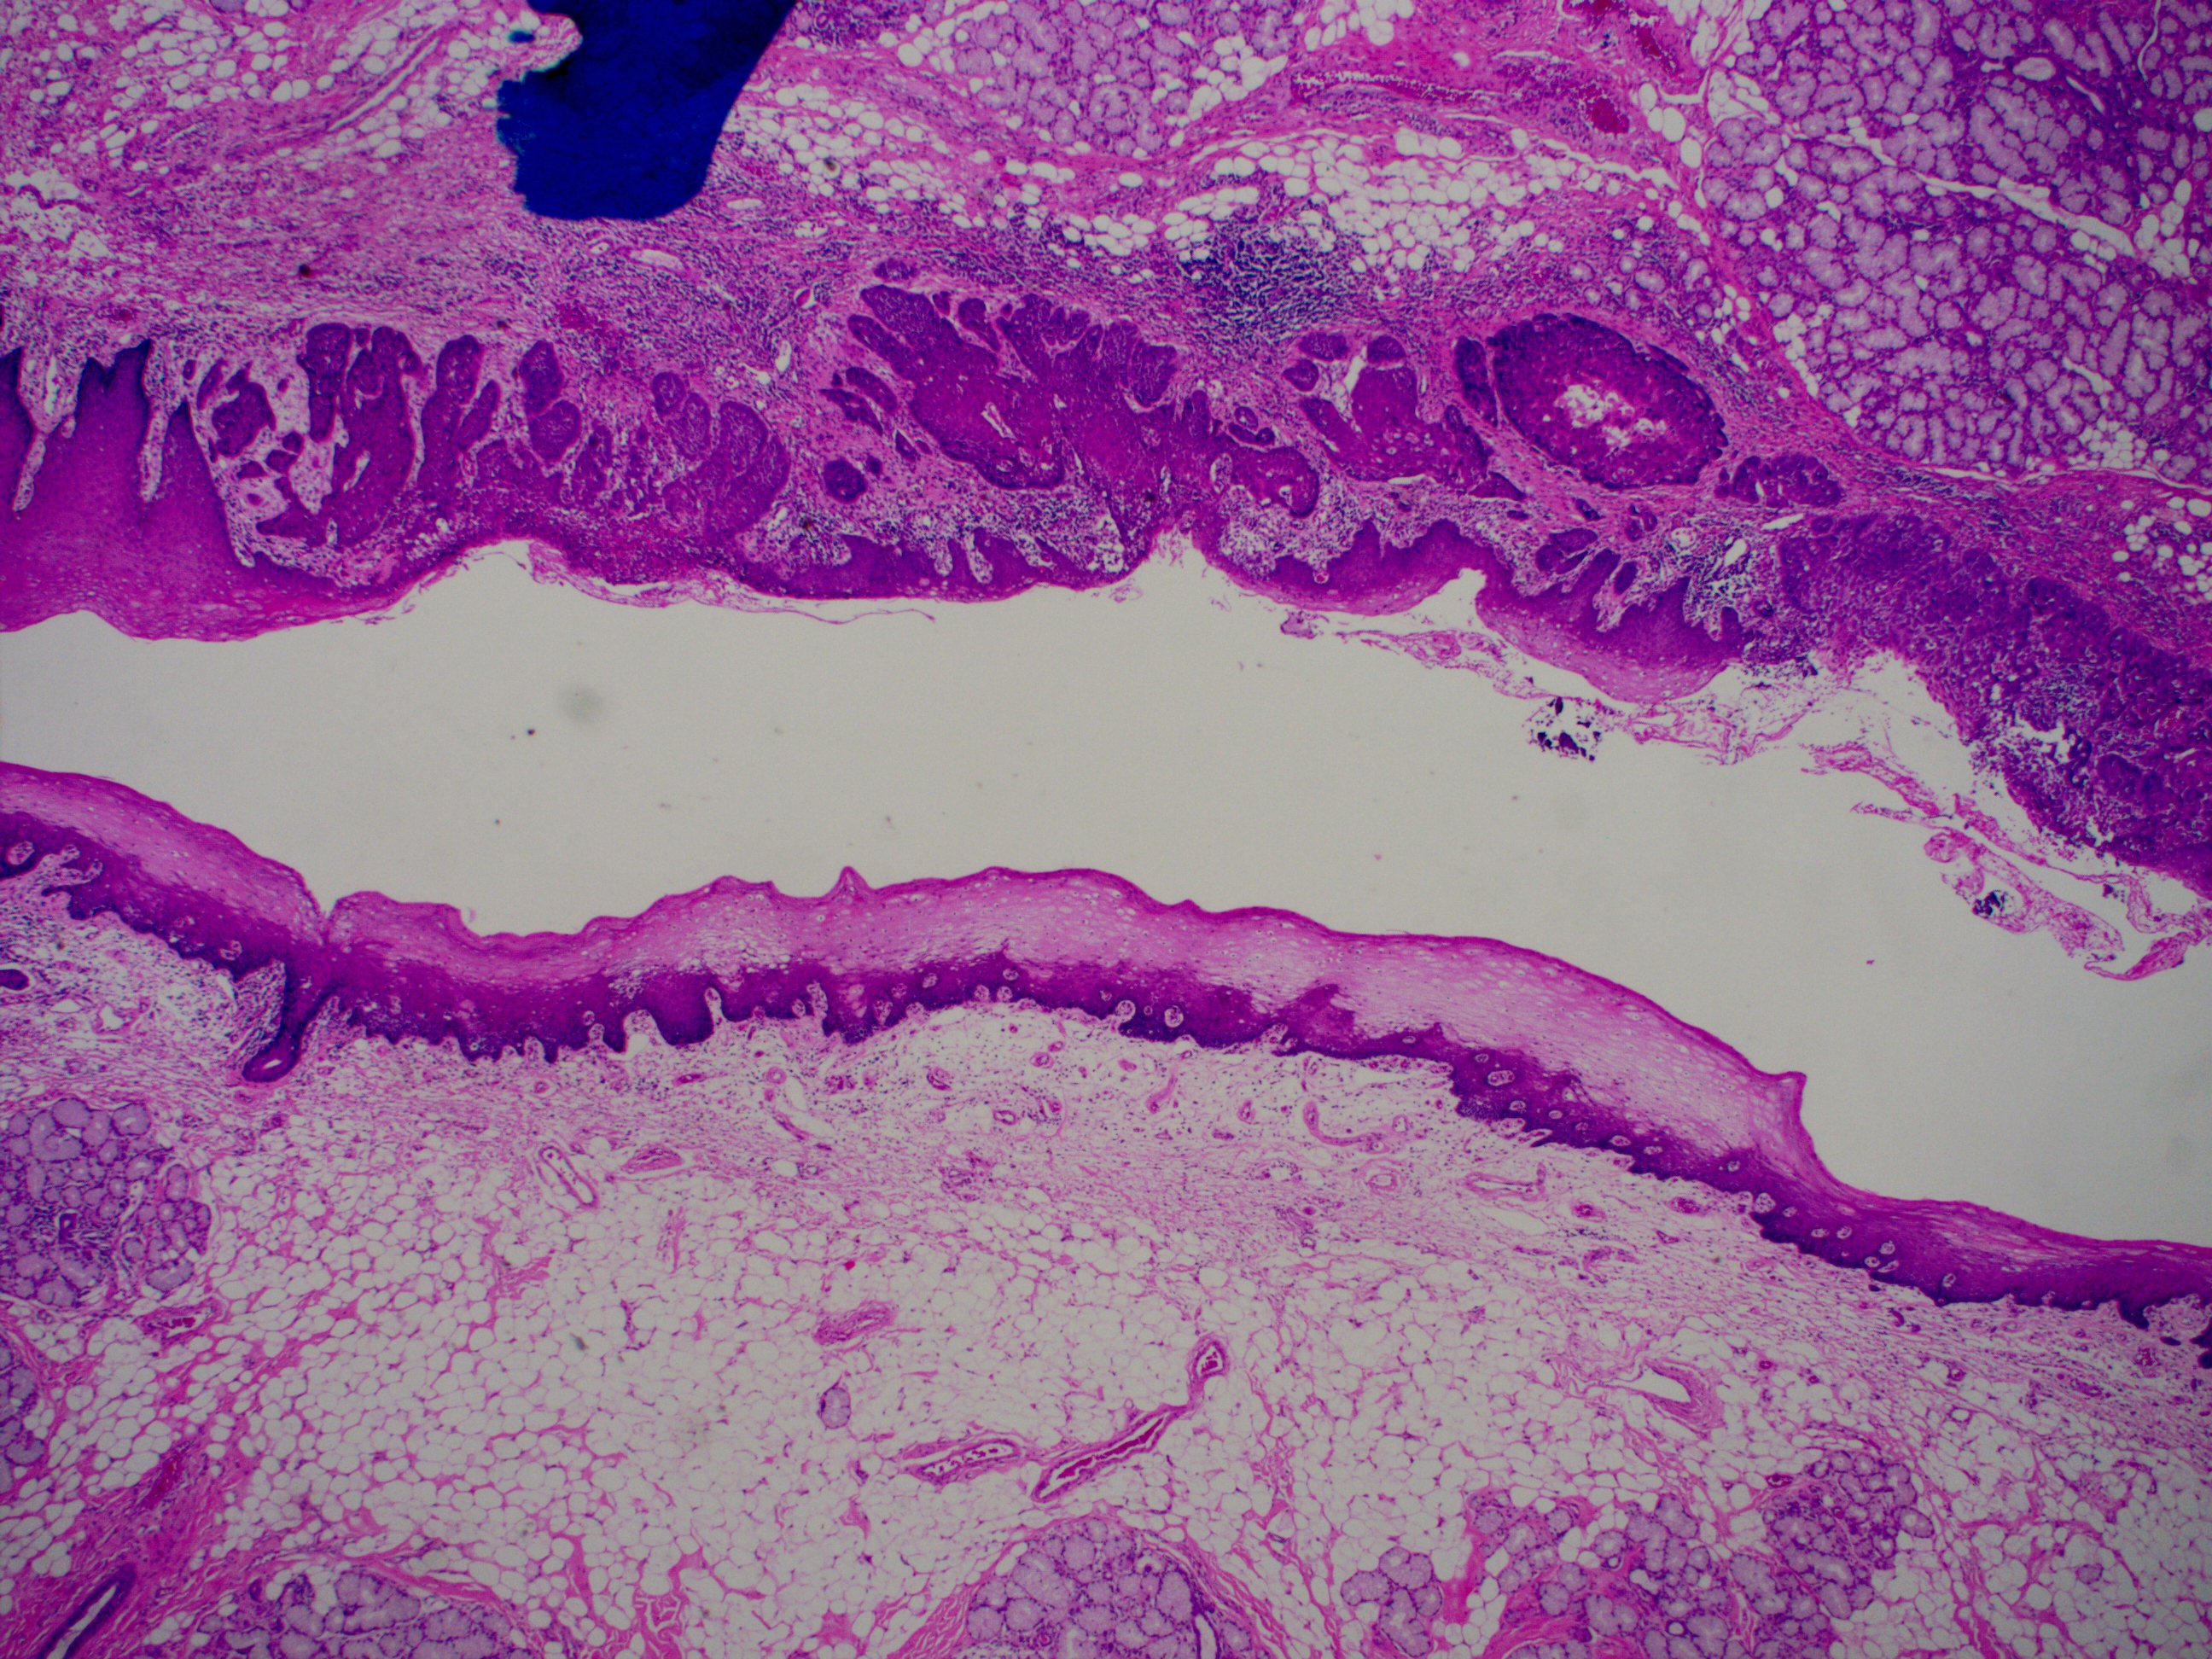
View 1: total magnification 20×.
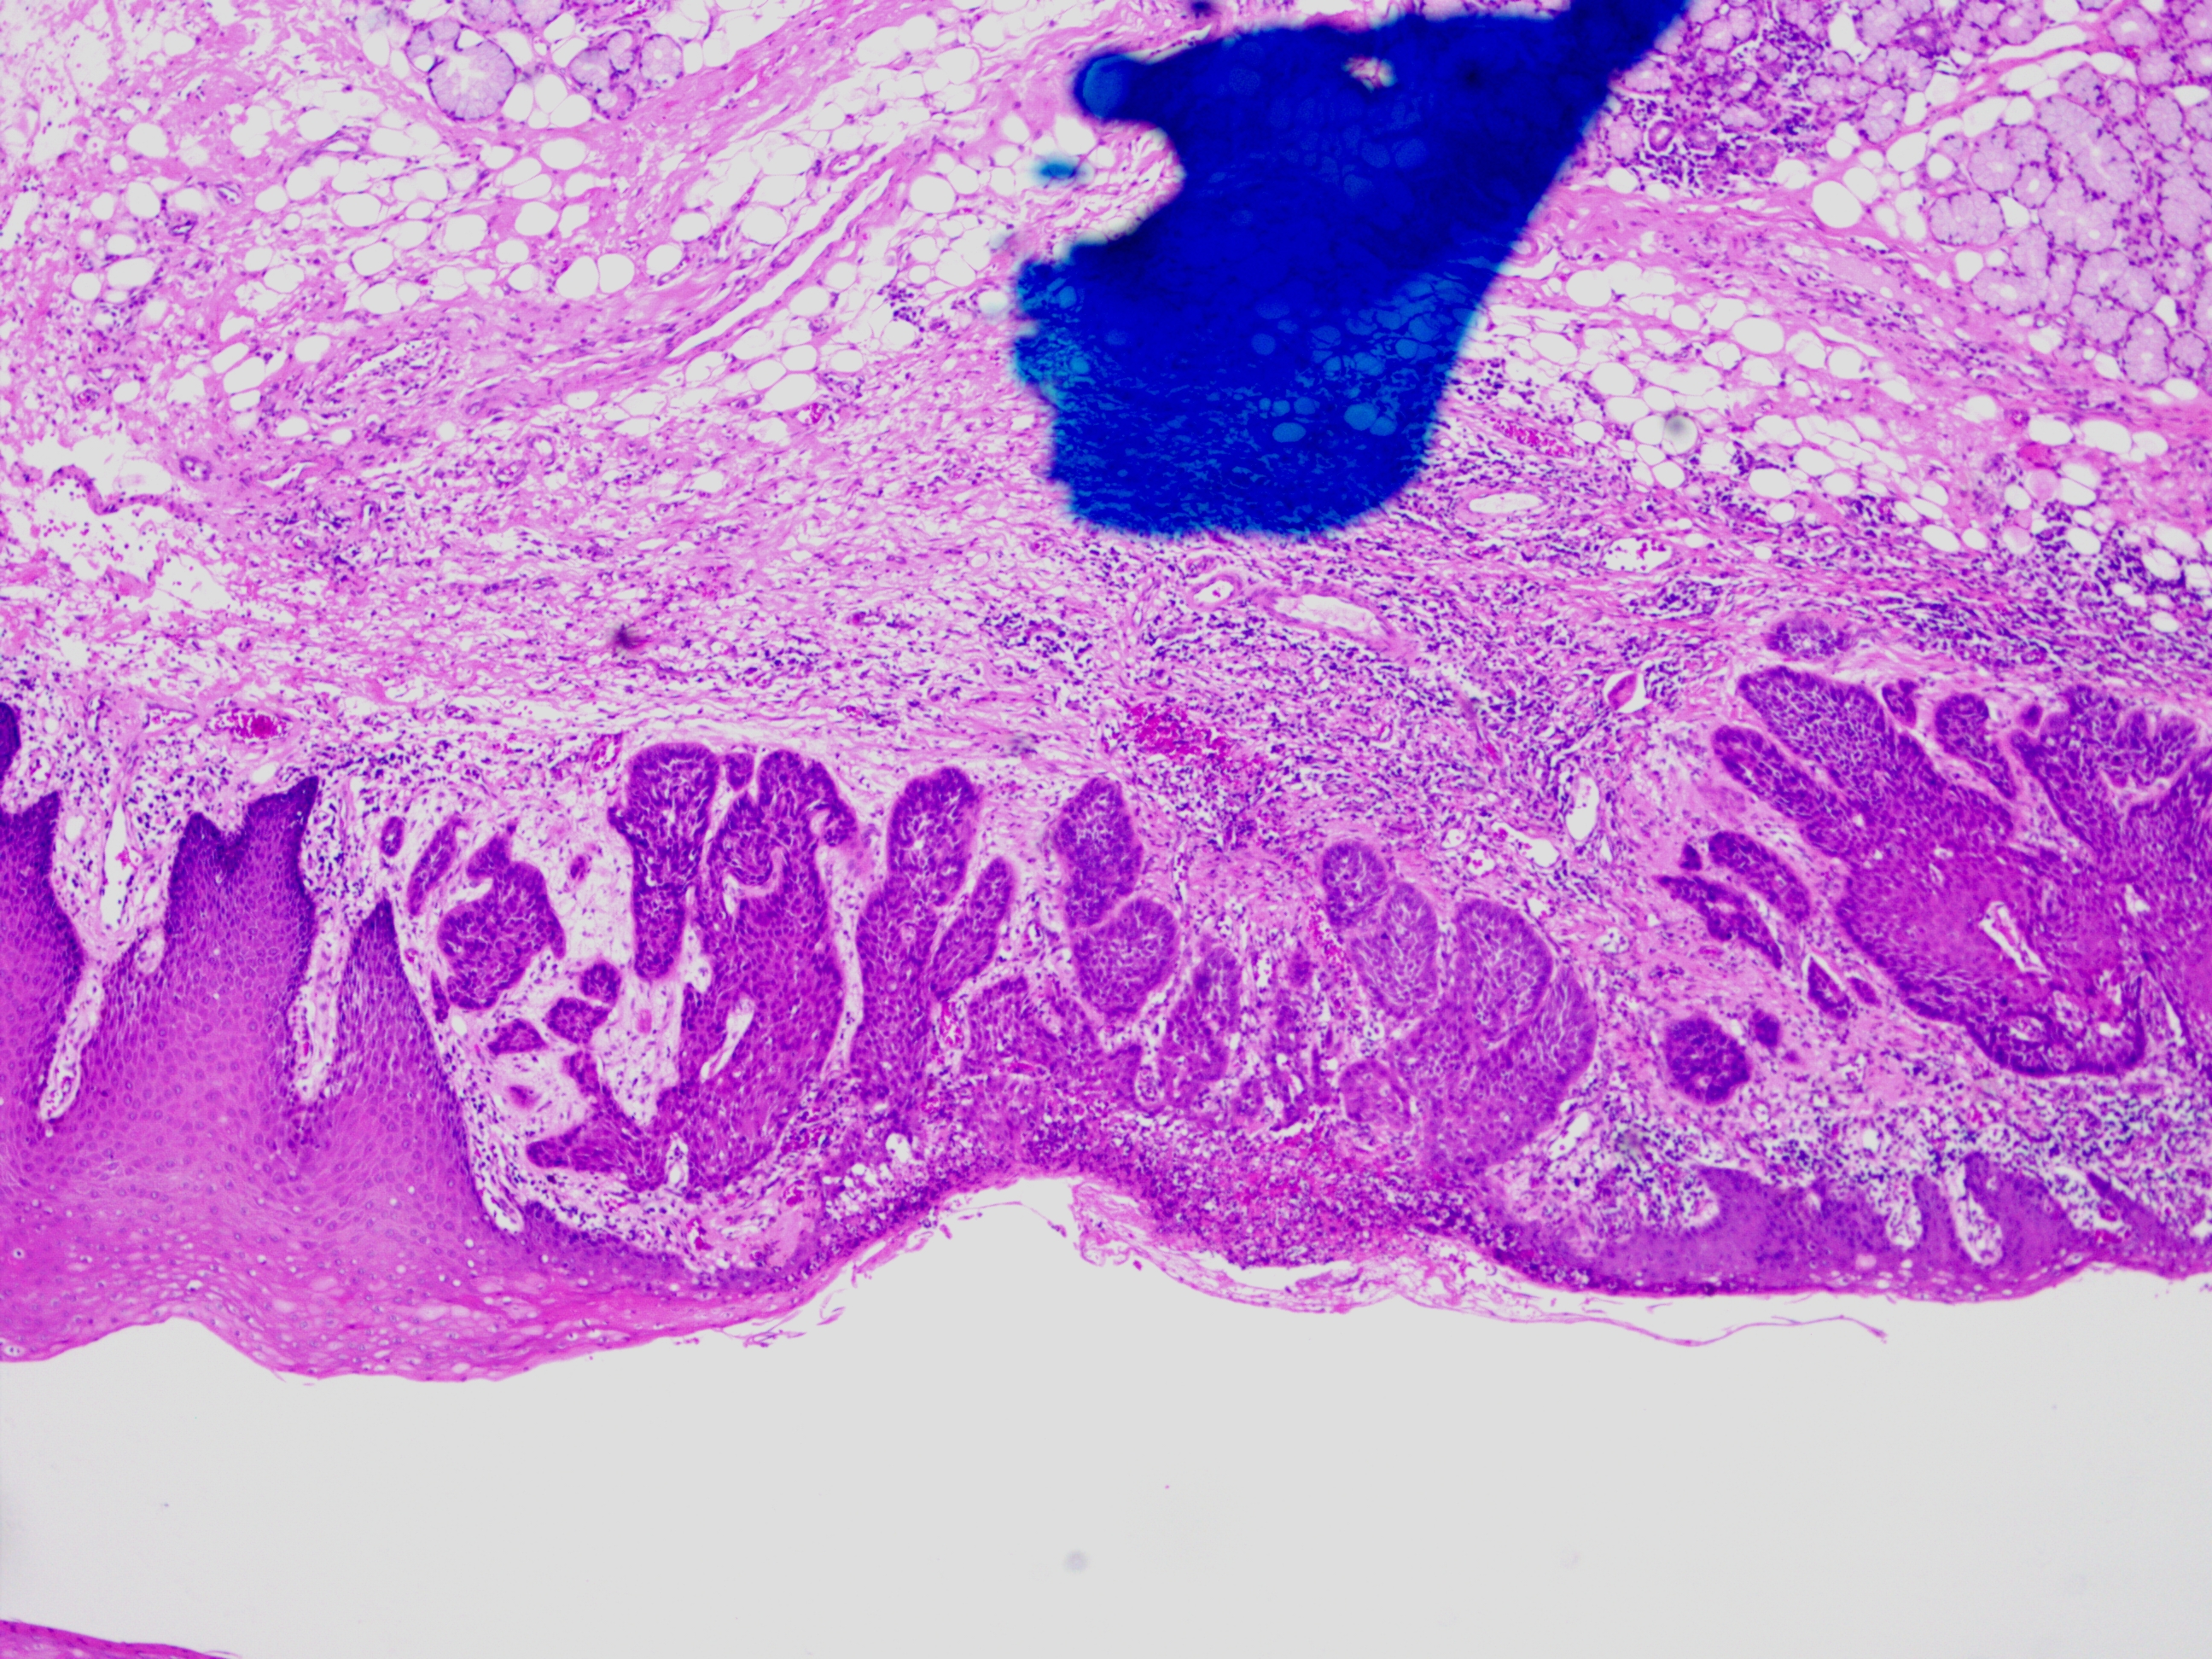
View 2: total magnification 40×.
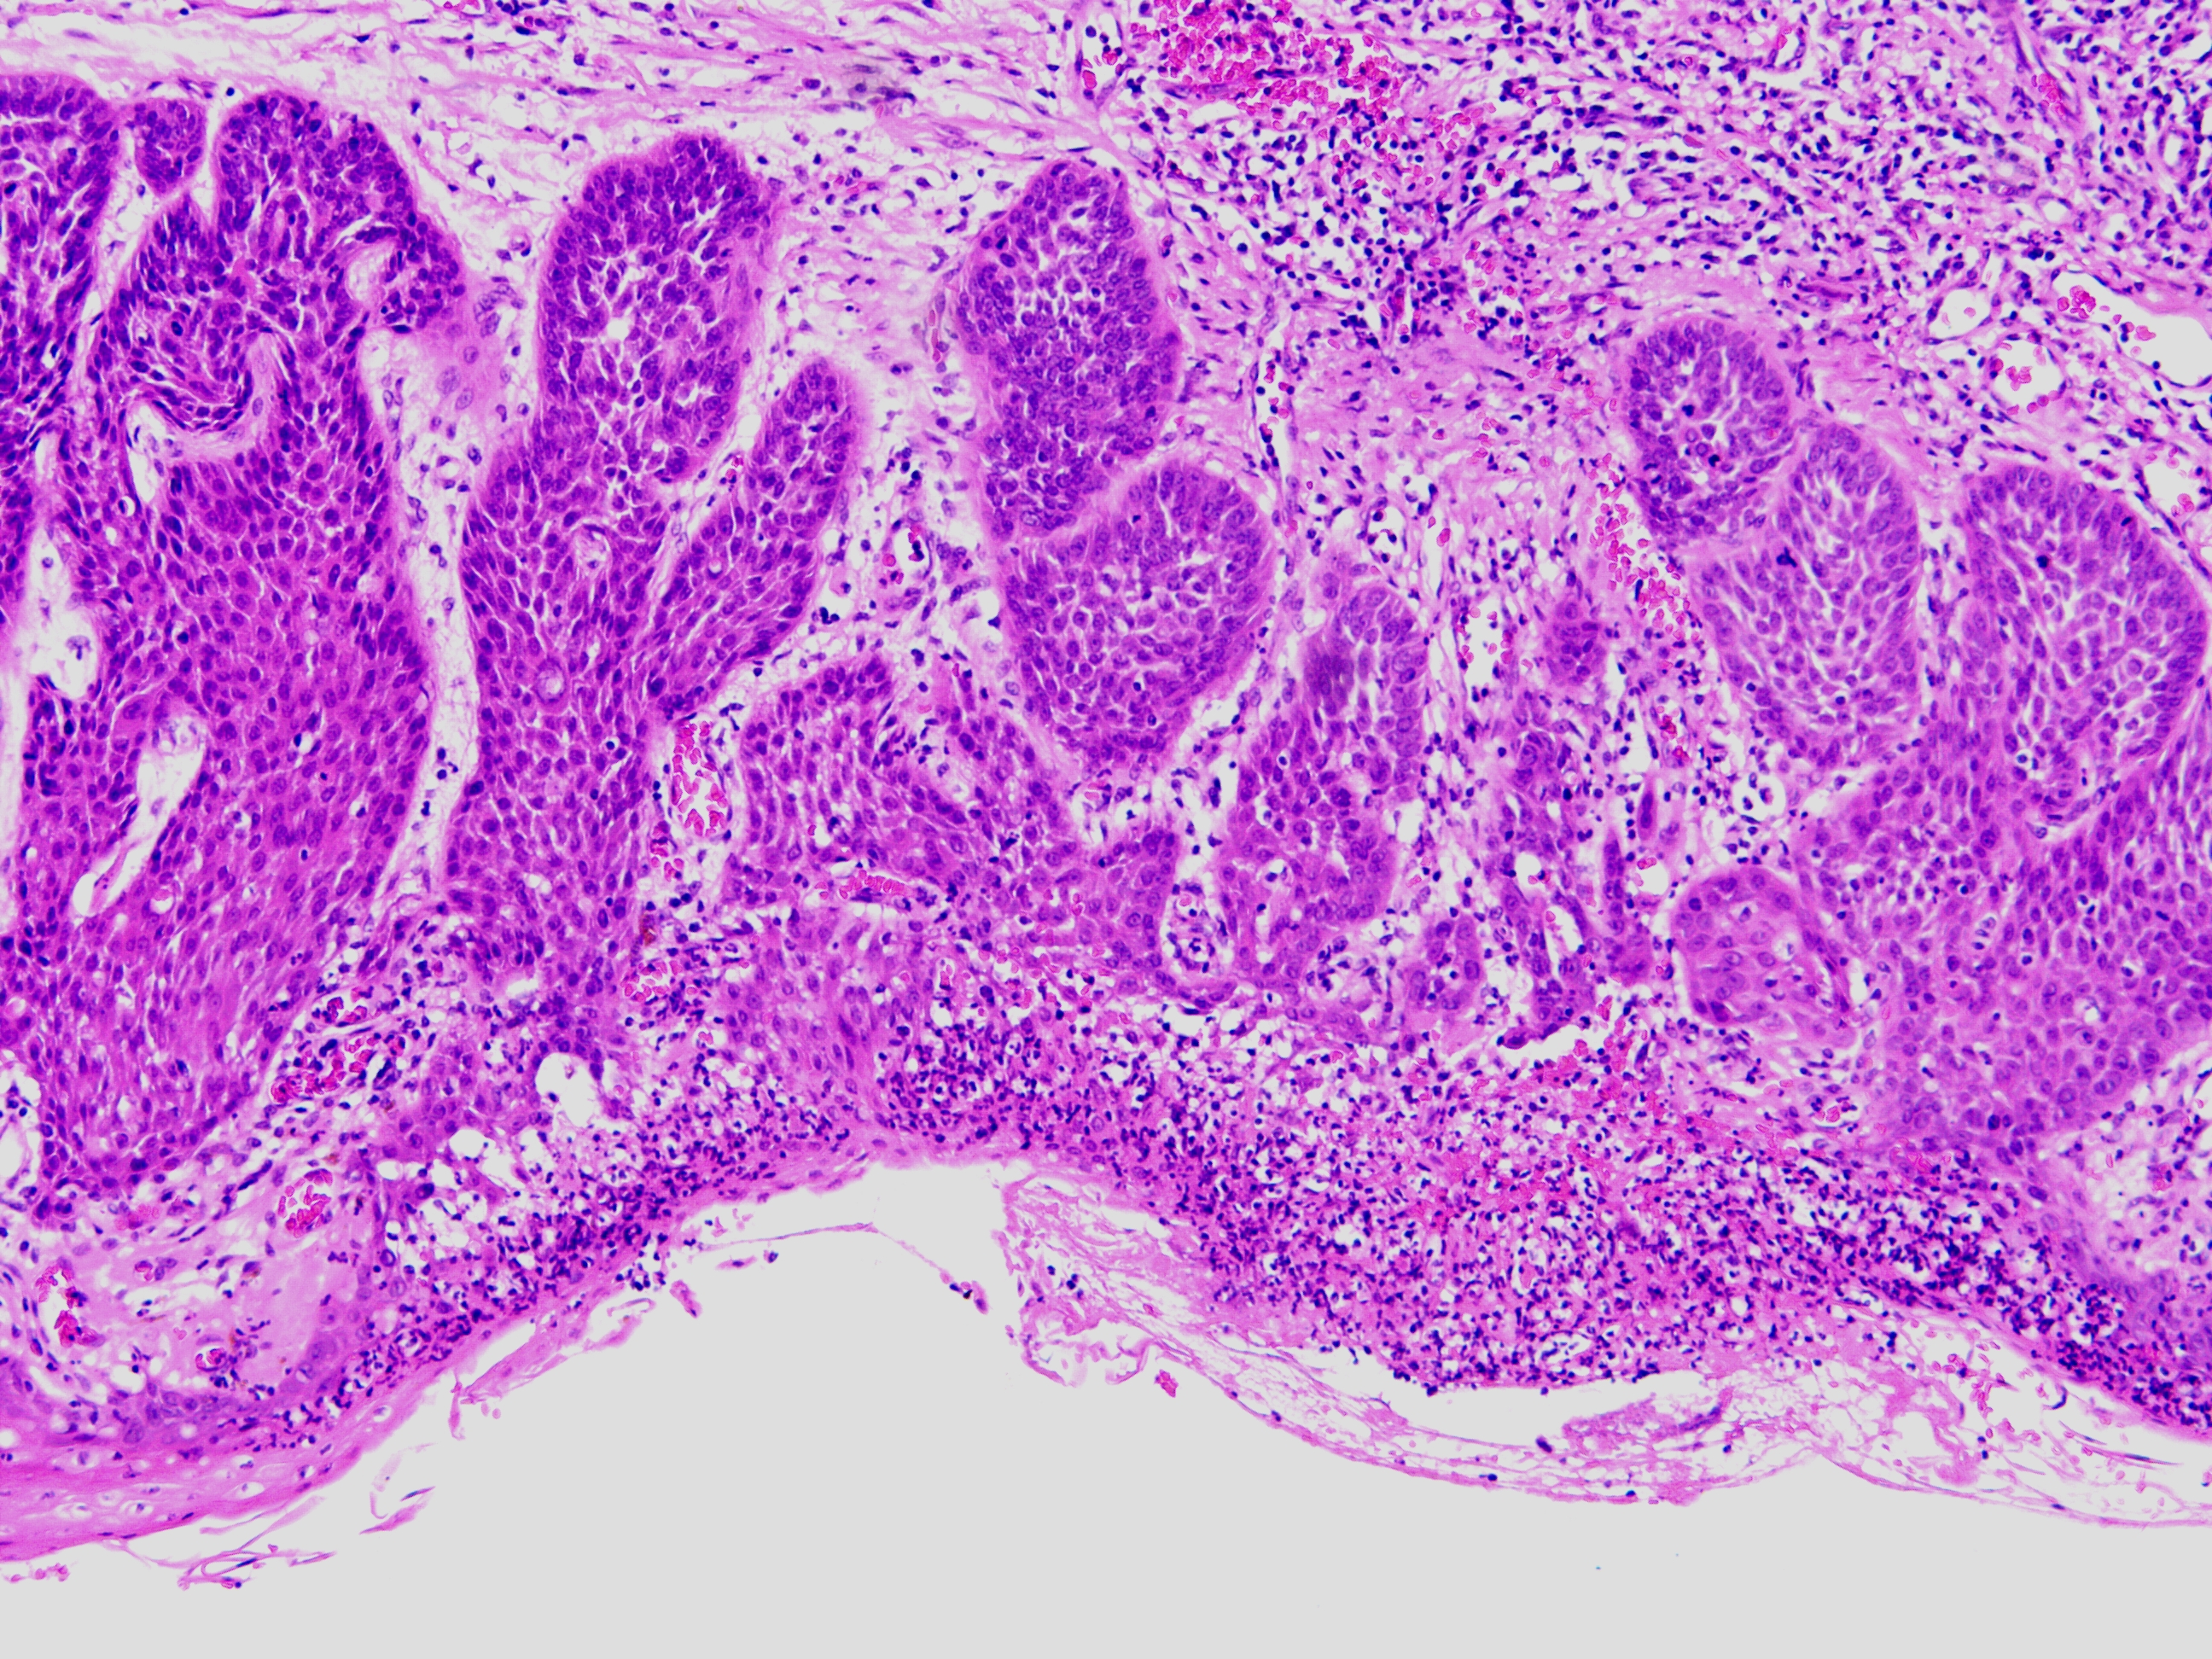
View 3: total magnification 100×.
Histology of a lesion of the inner cheek (H&E). The pathologist photographed the tumor.
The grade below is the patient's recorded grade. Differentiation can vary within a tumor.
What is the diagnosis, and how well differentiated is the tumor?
Oral squamous cell carcinoma, moderately differentiated.